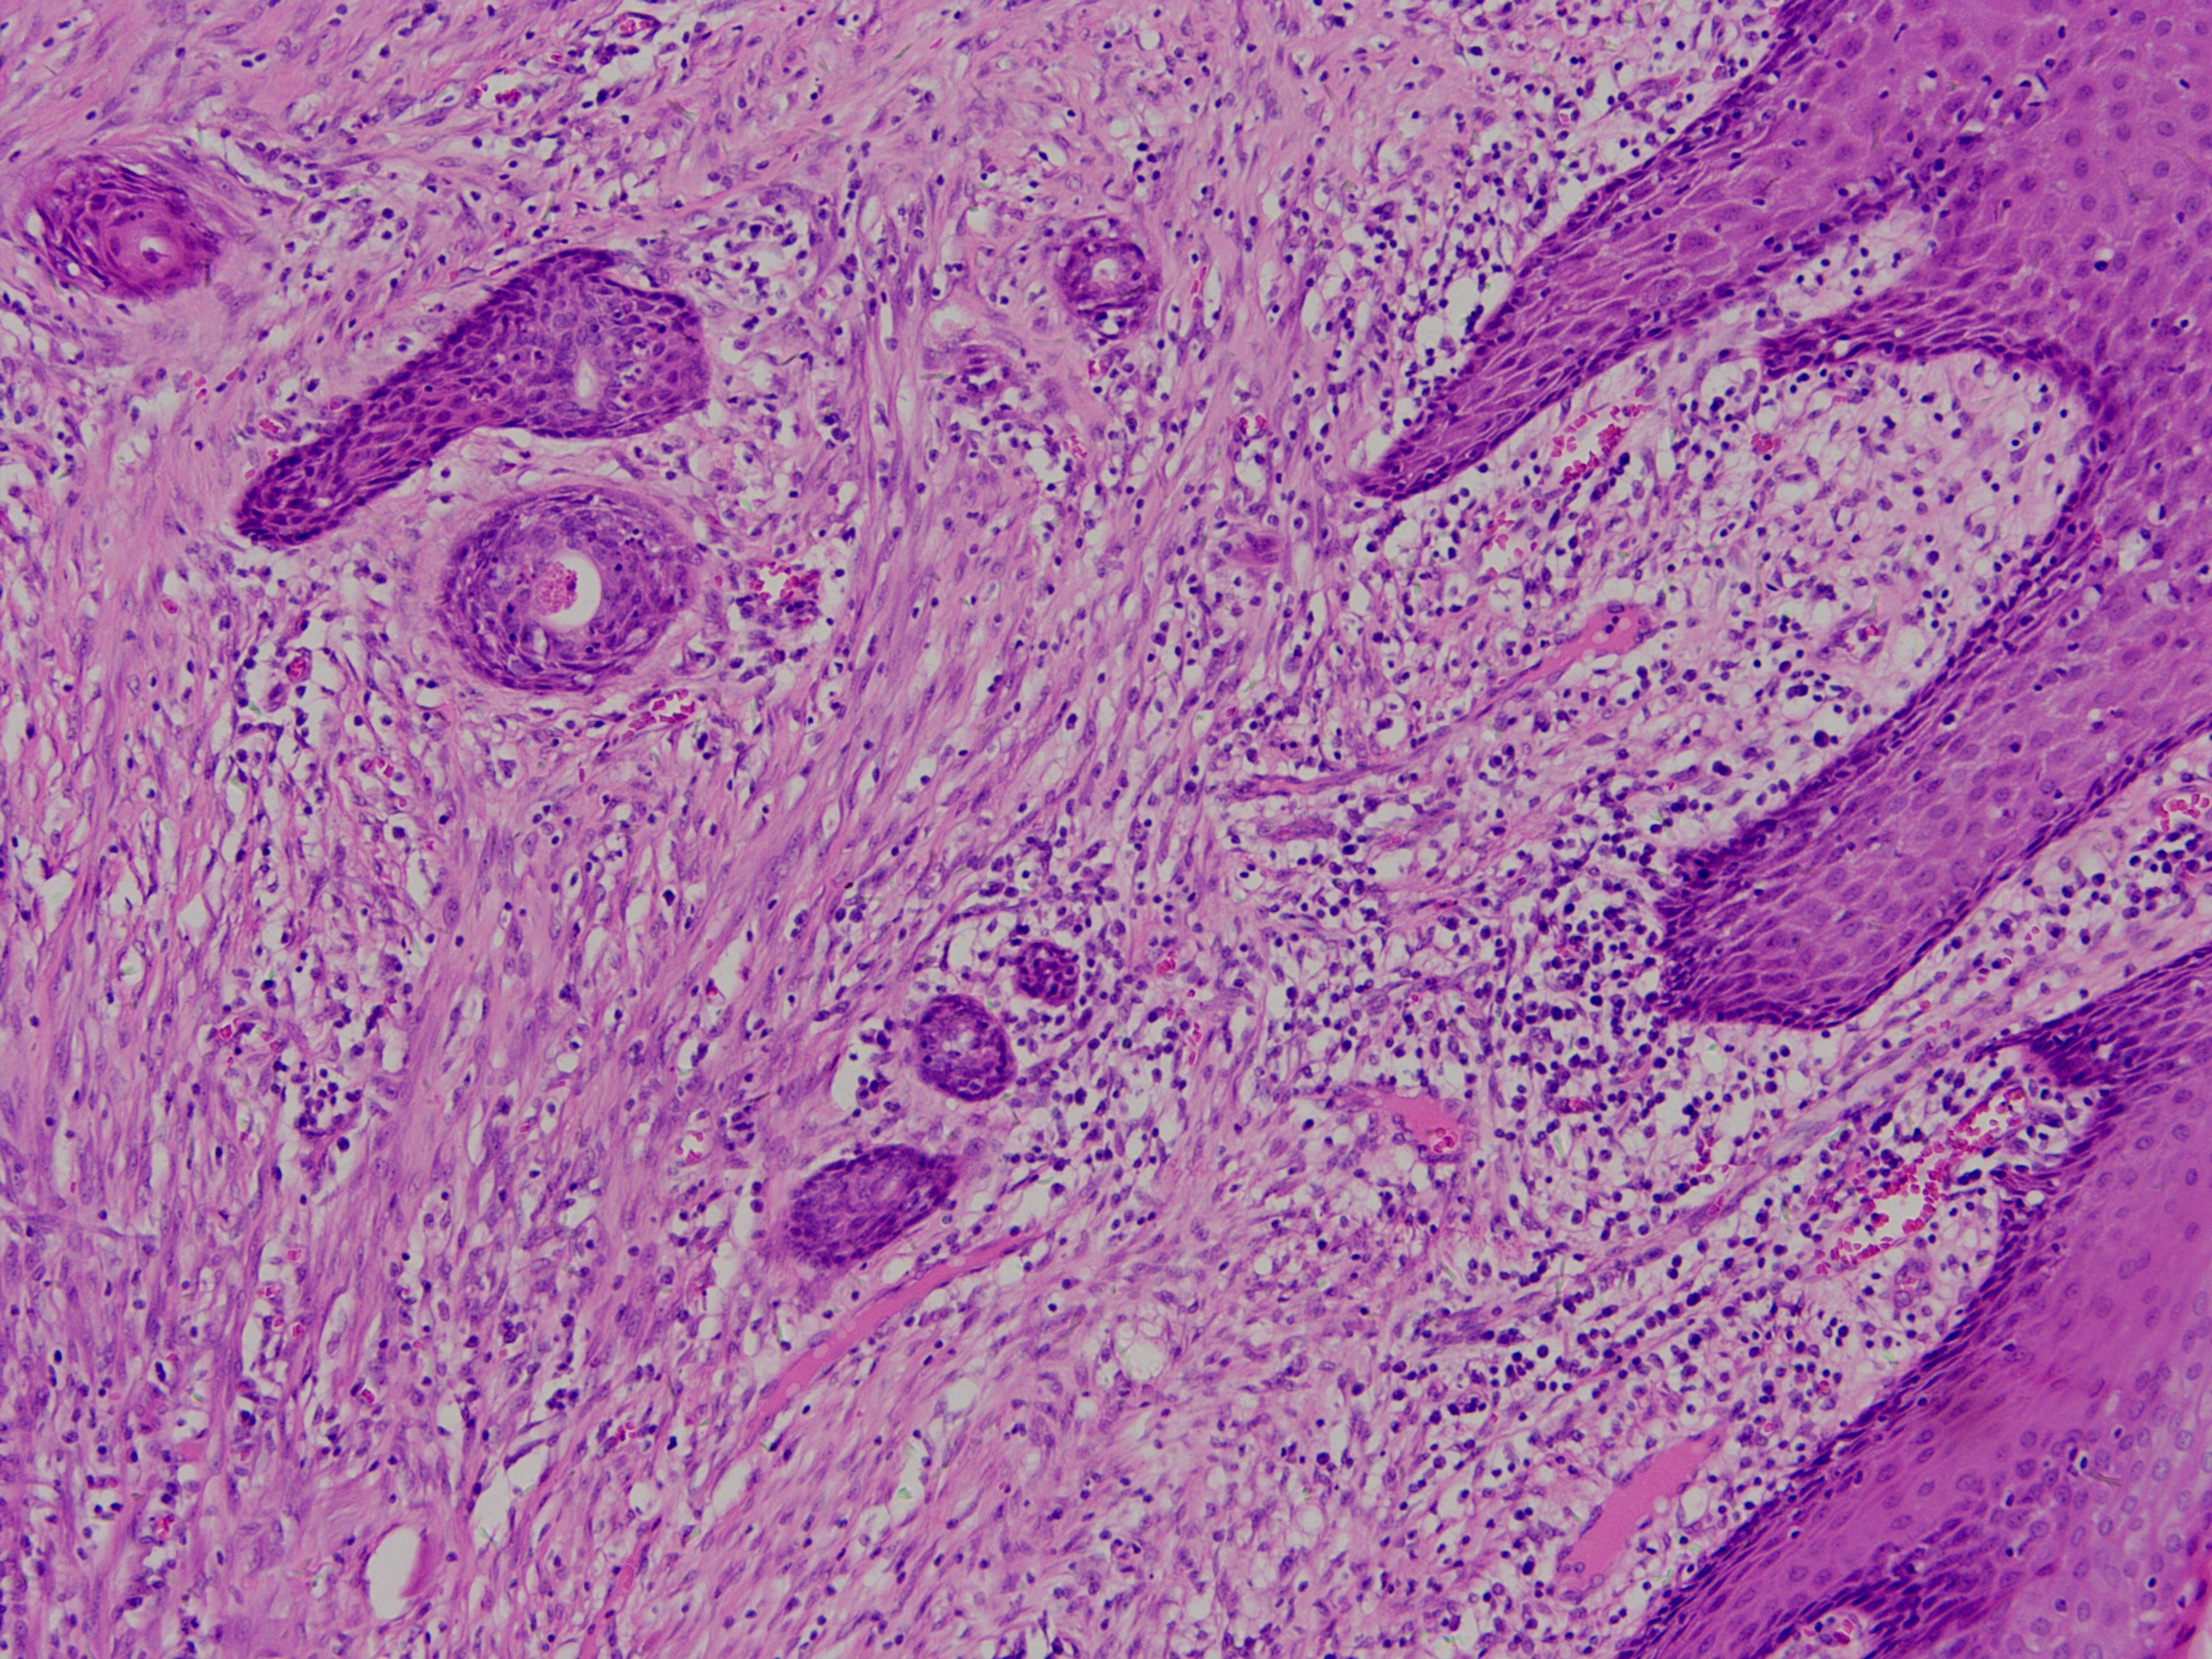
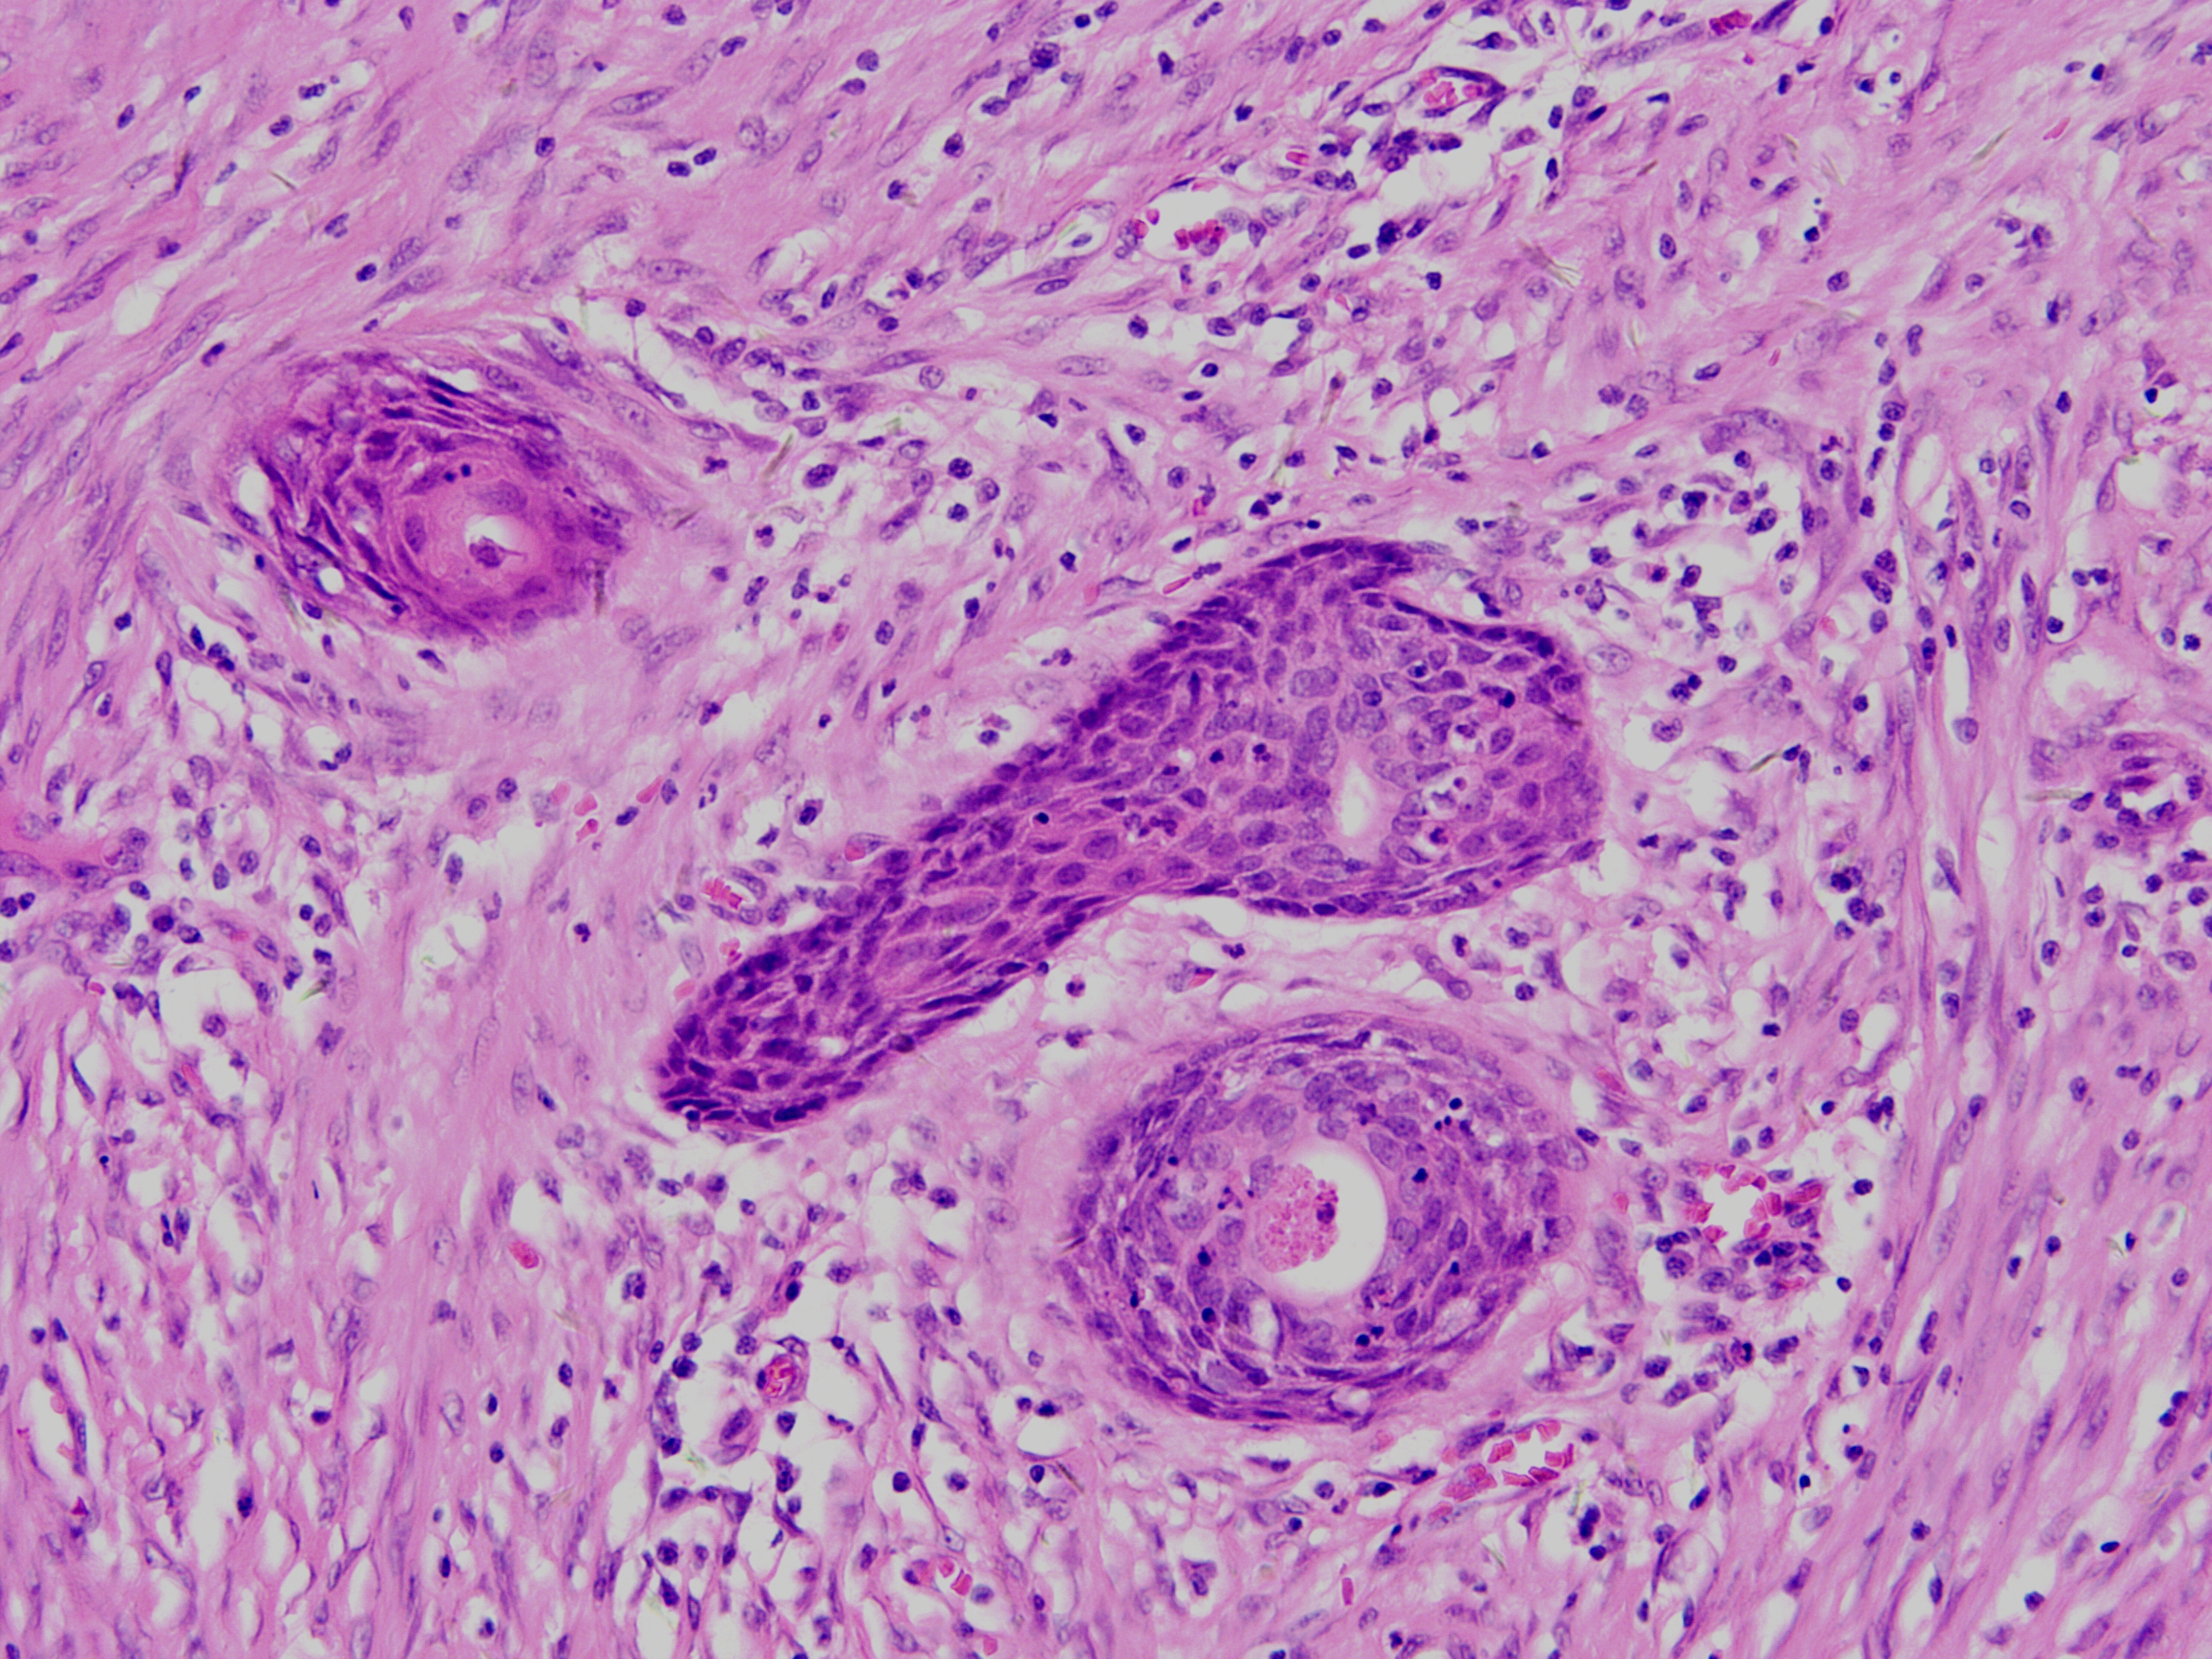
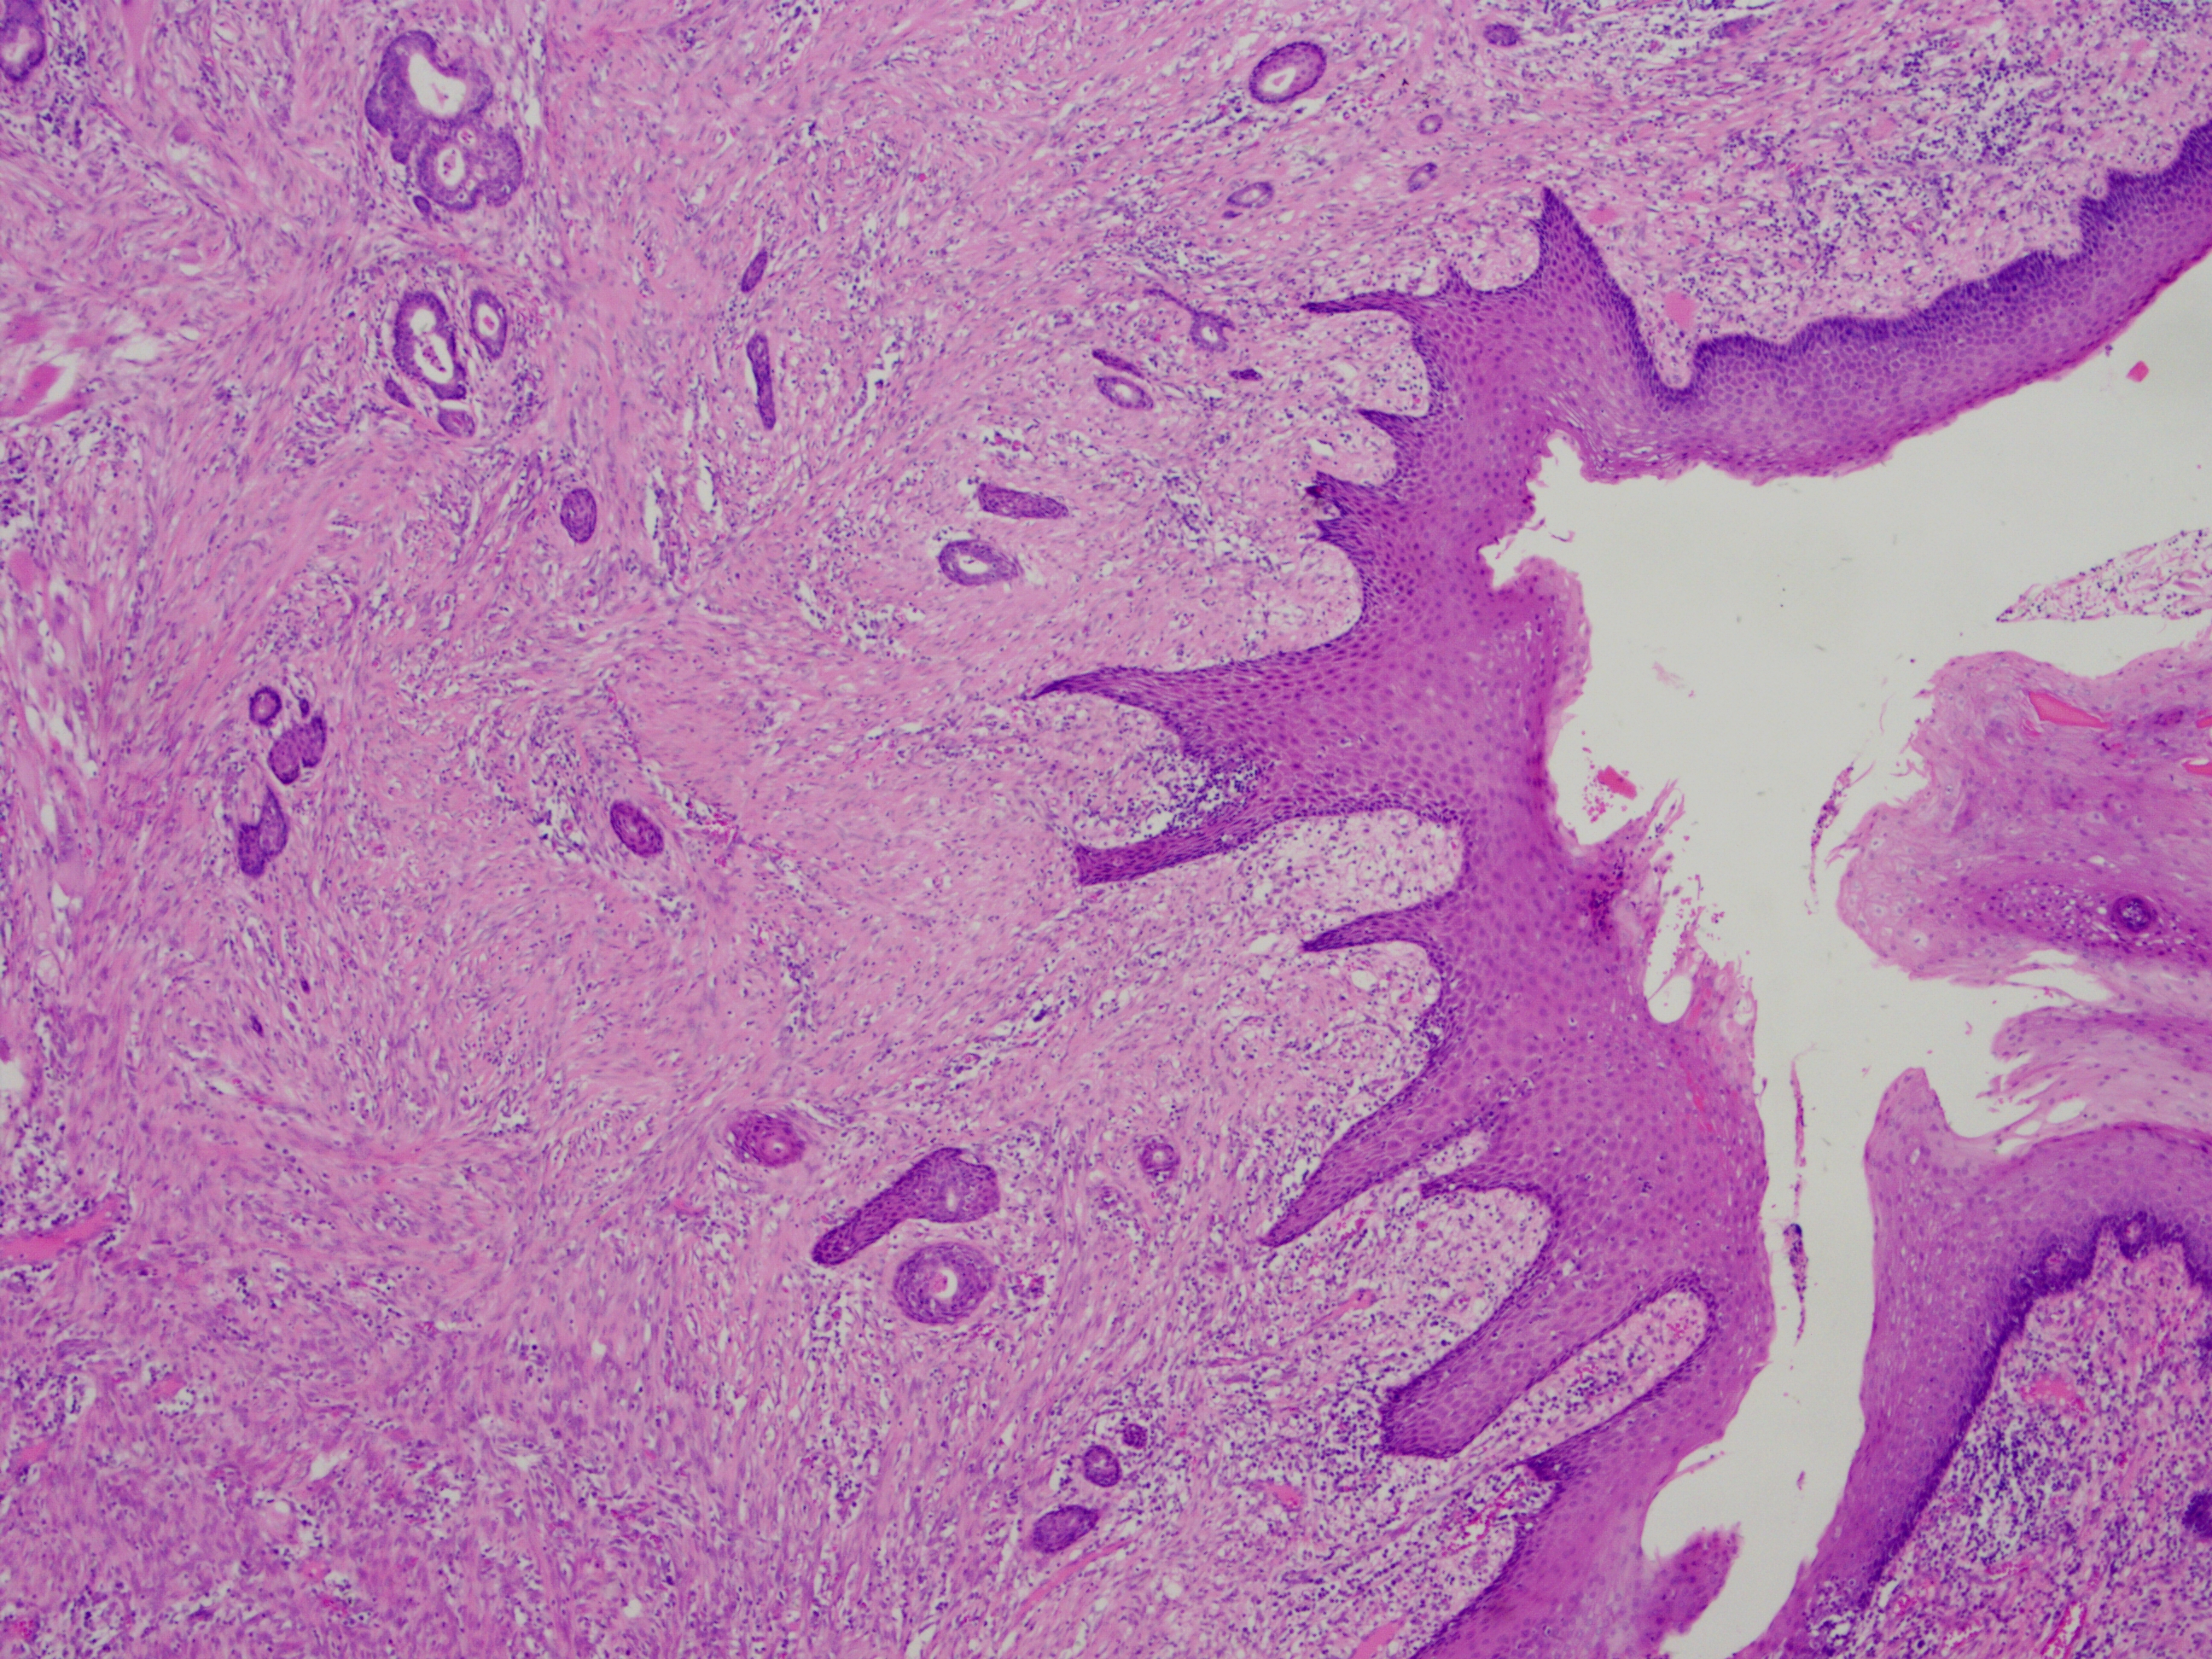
Hematoxylin and eosin section from the tongue, with the lesion photographed through the microscope with objectives of 10×, 20× and 4×, in that order.
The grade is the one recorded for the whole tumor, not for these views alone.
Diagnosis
Moderately differentiated oral squamous cell carcinoma.